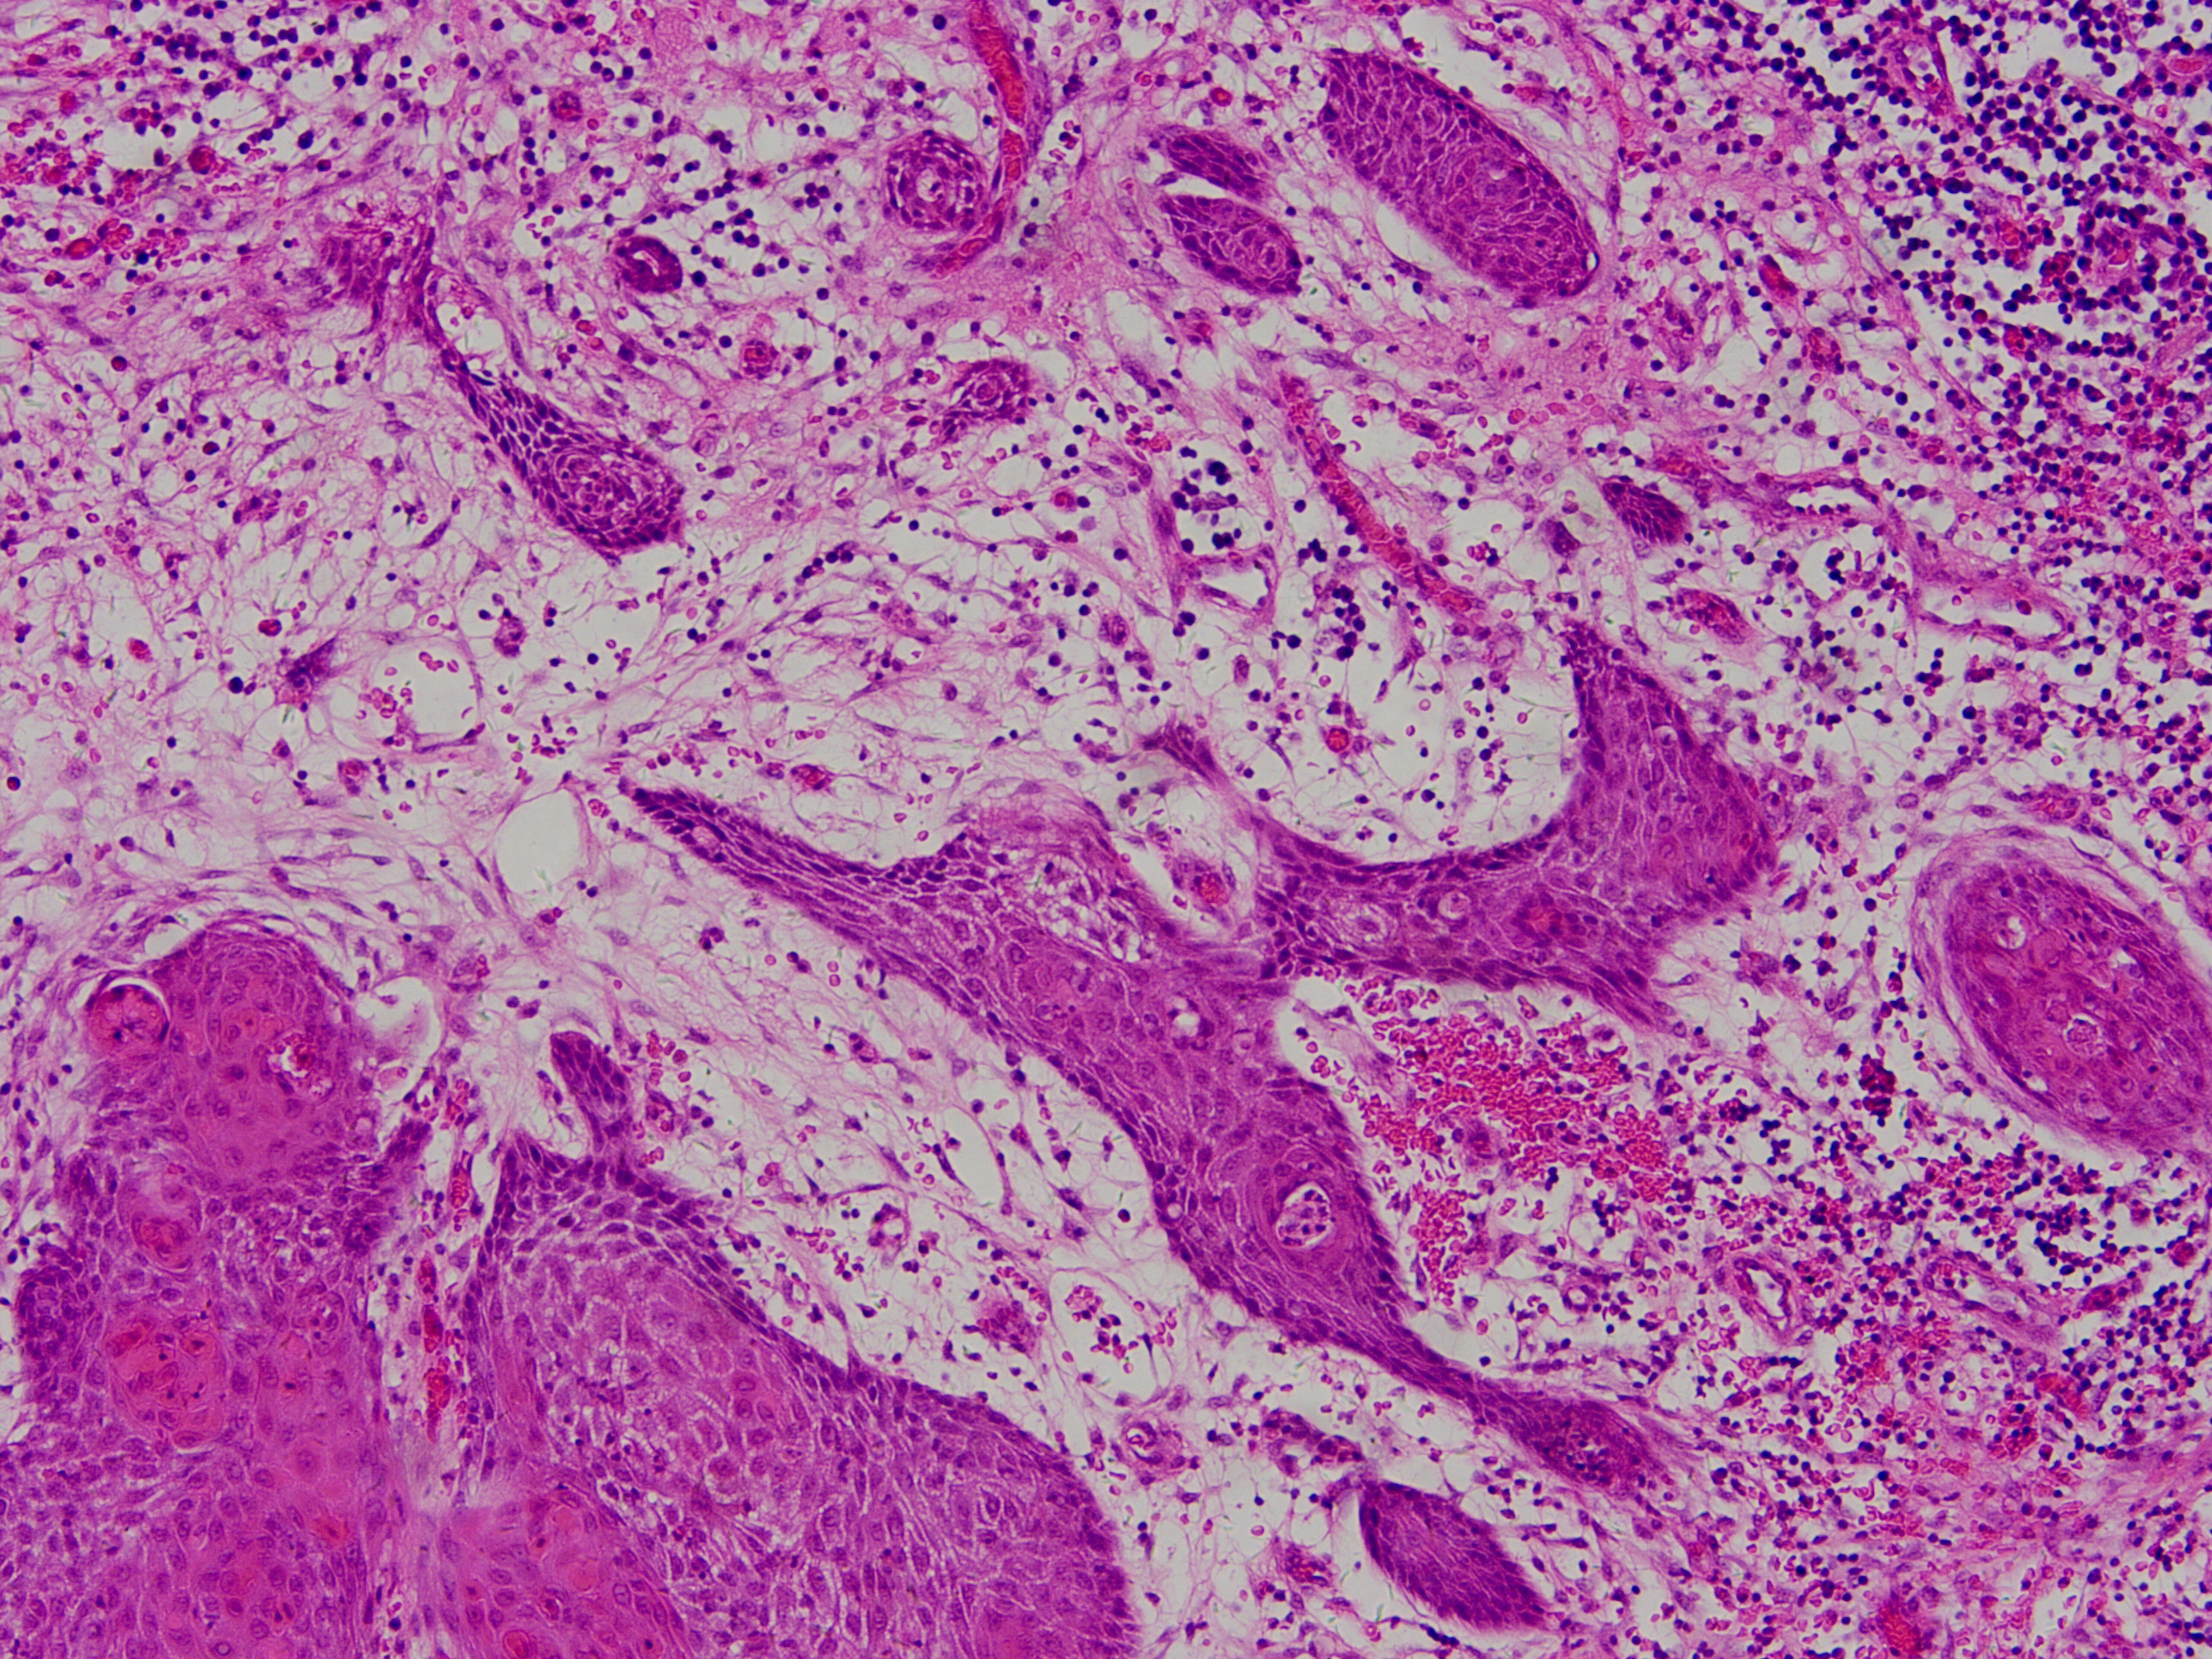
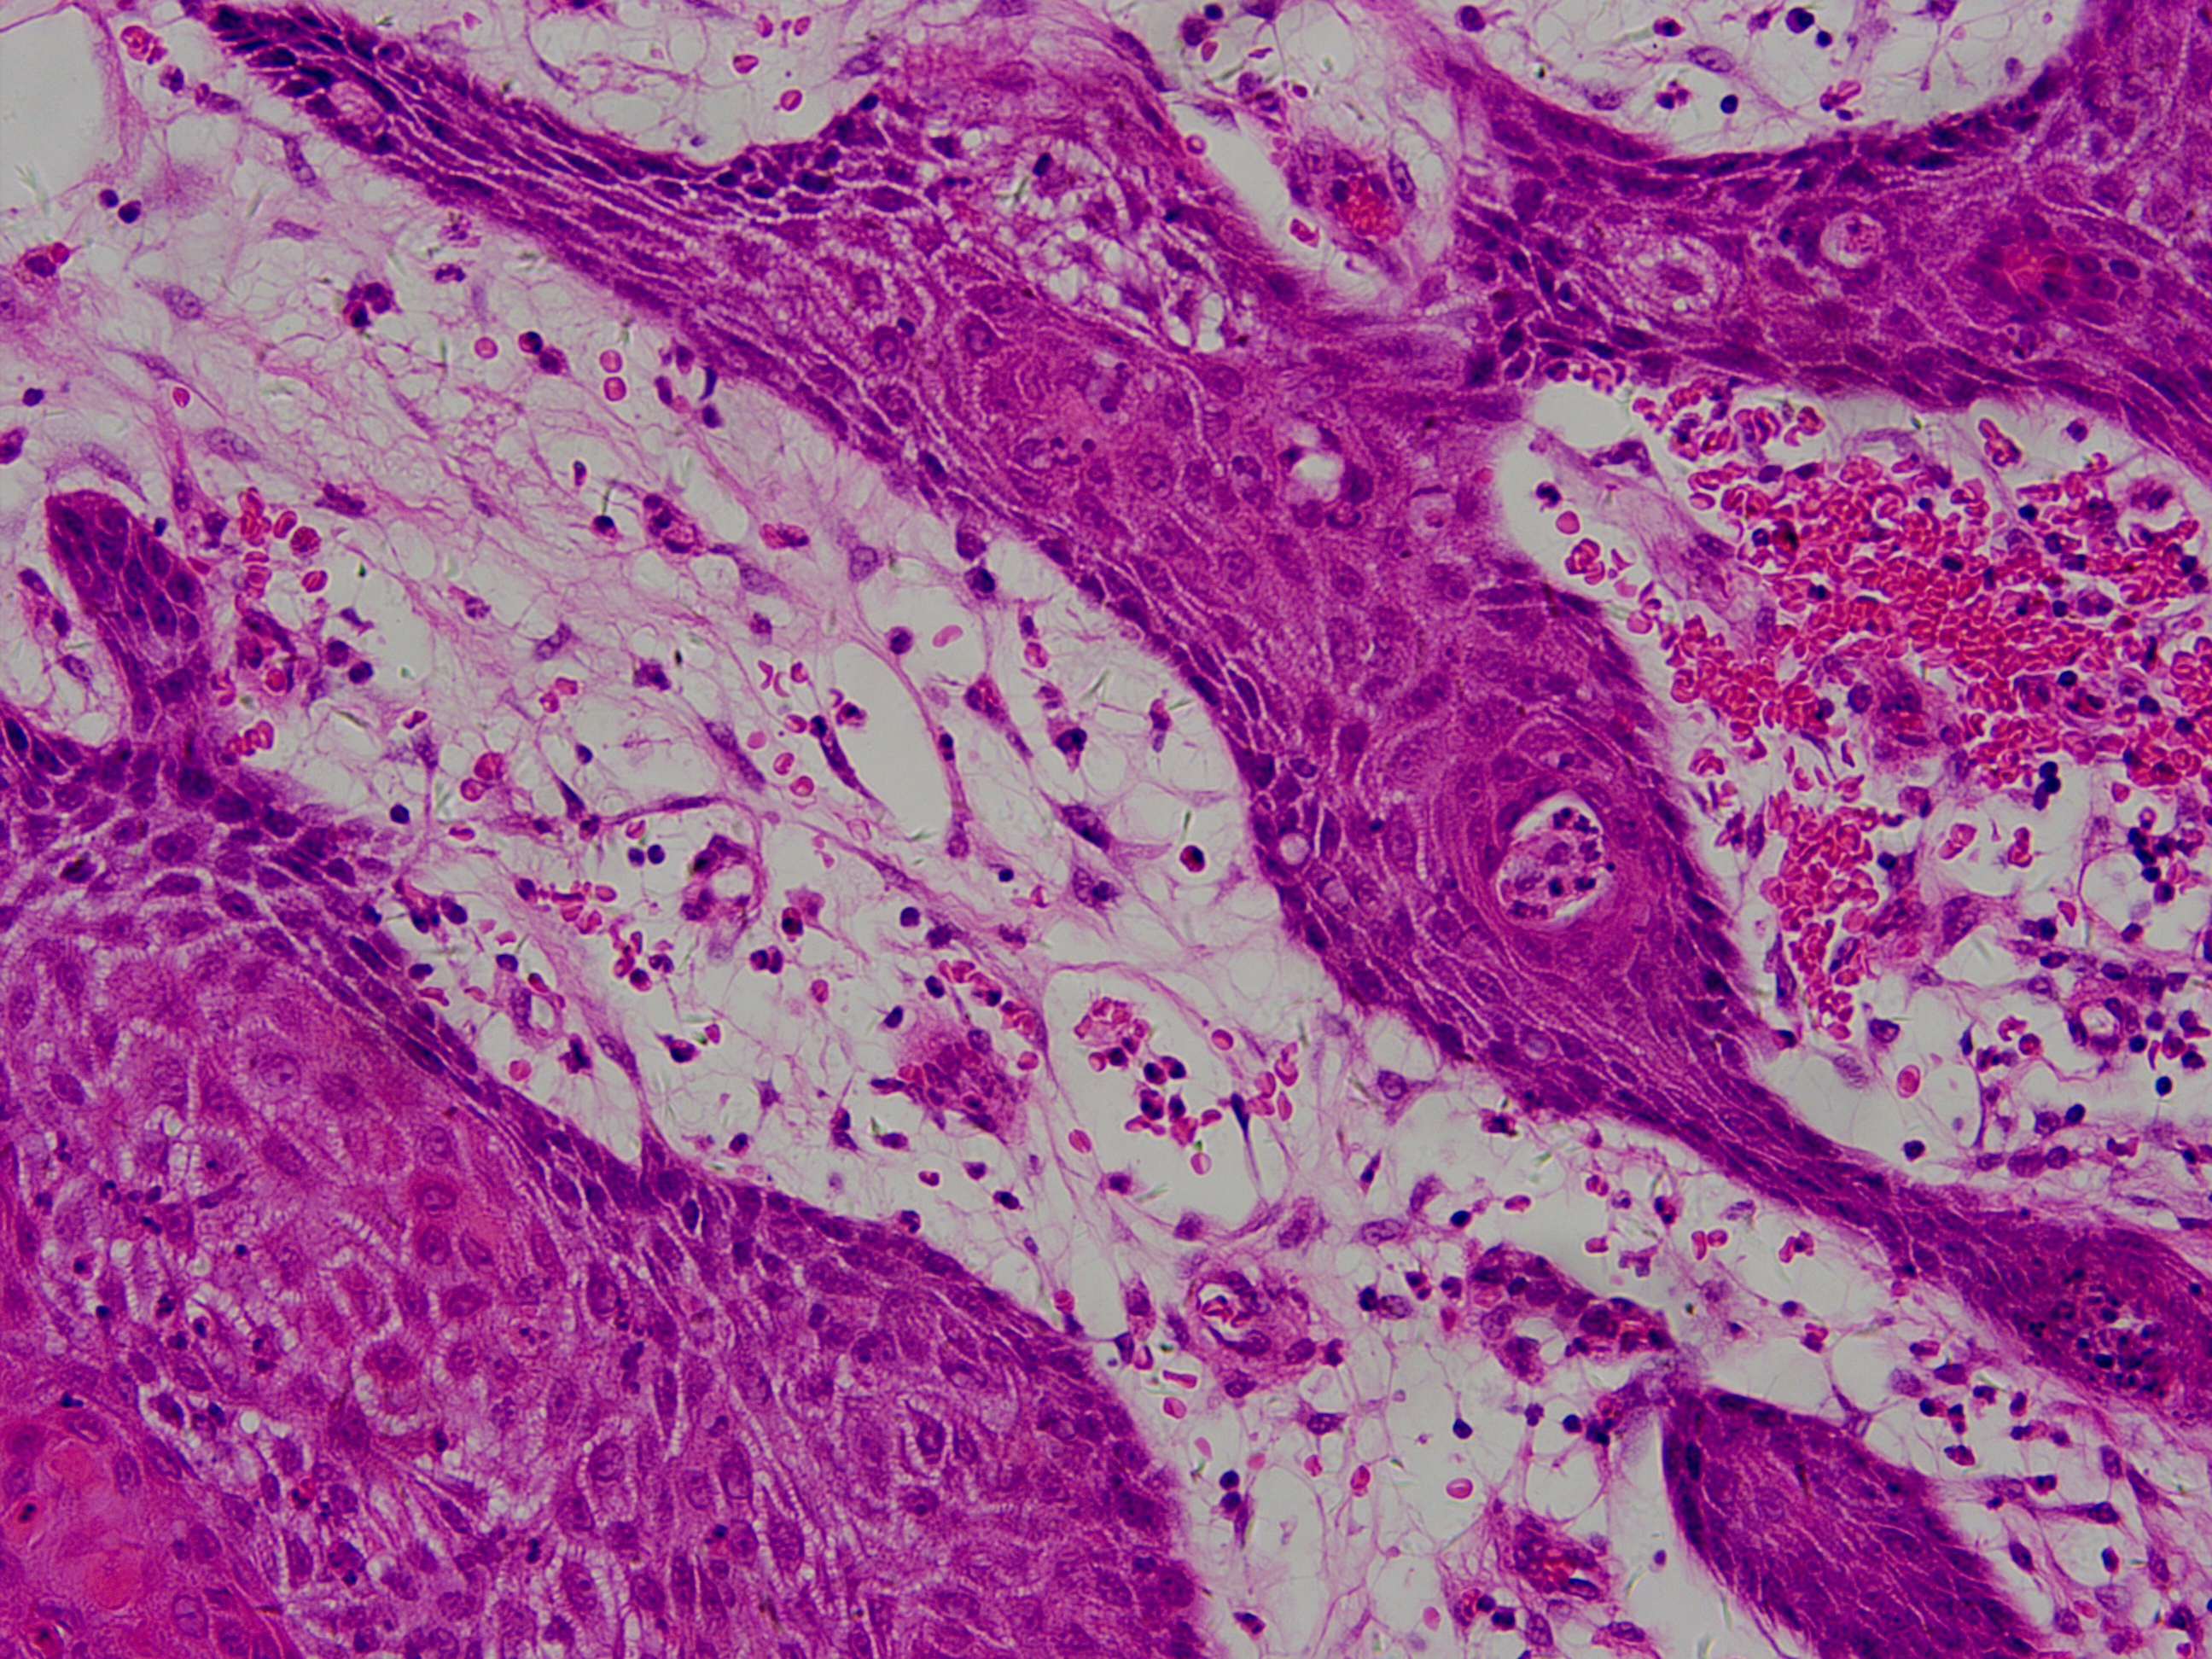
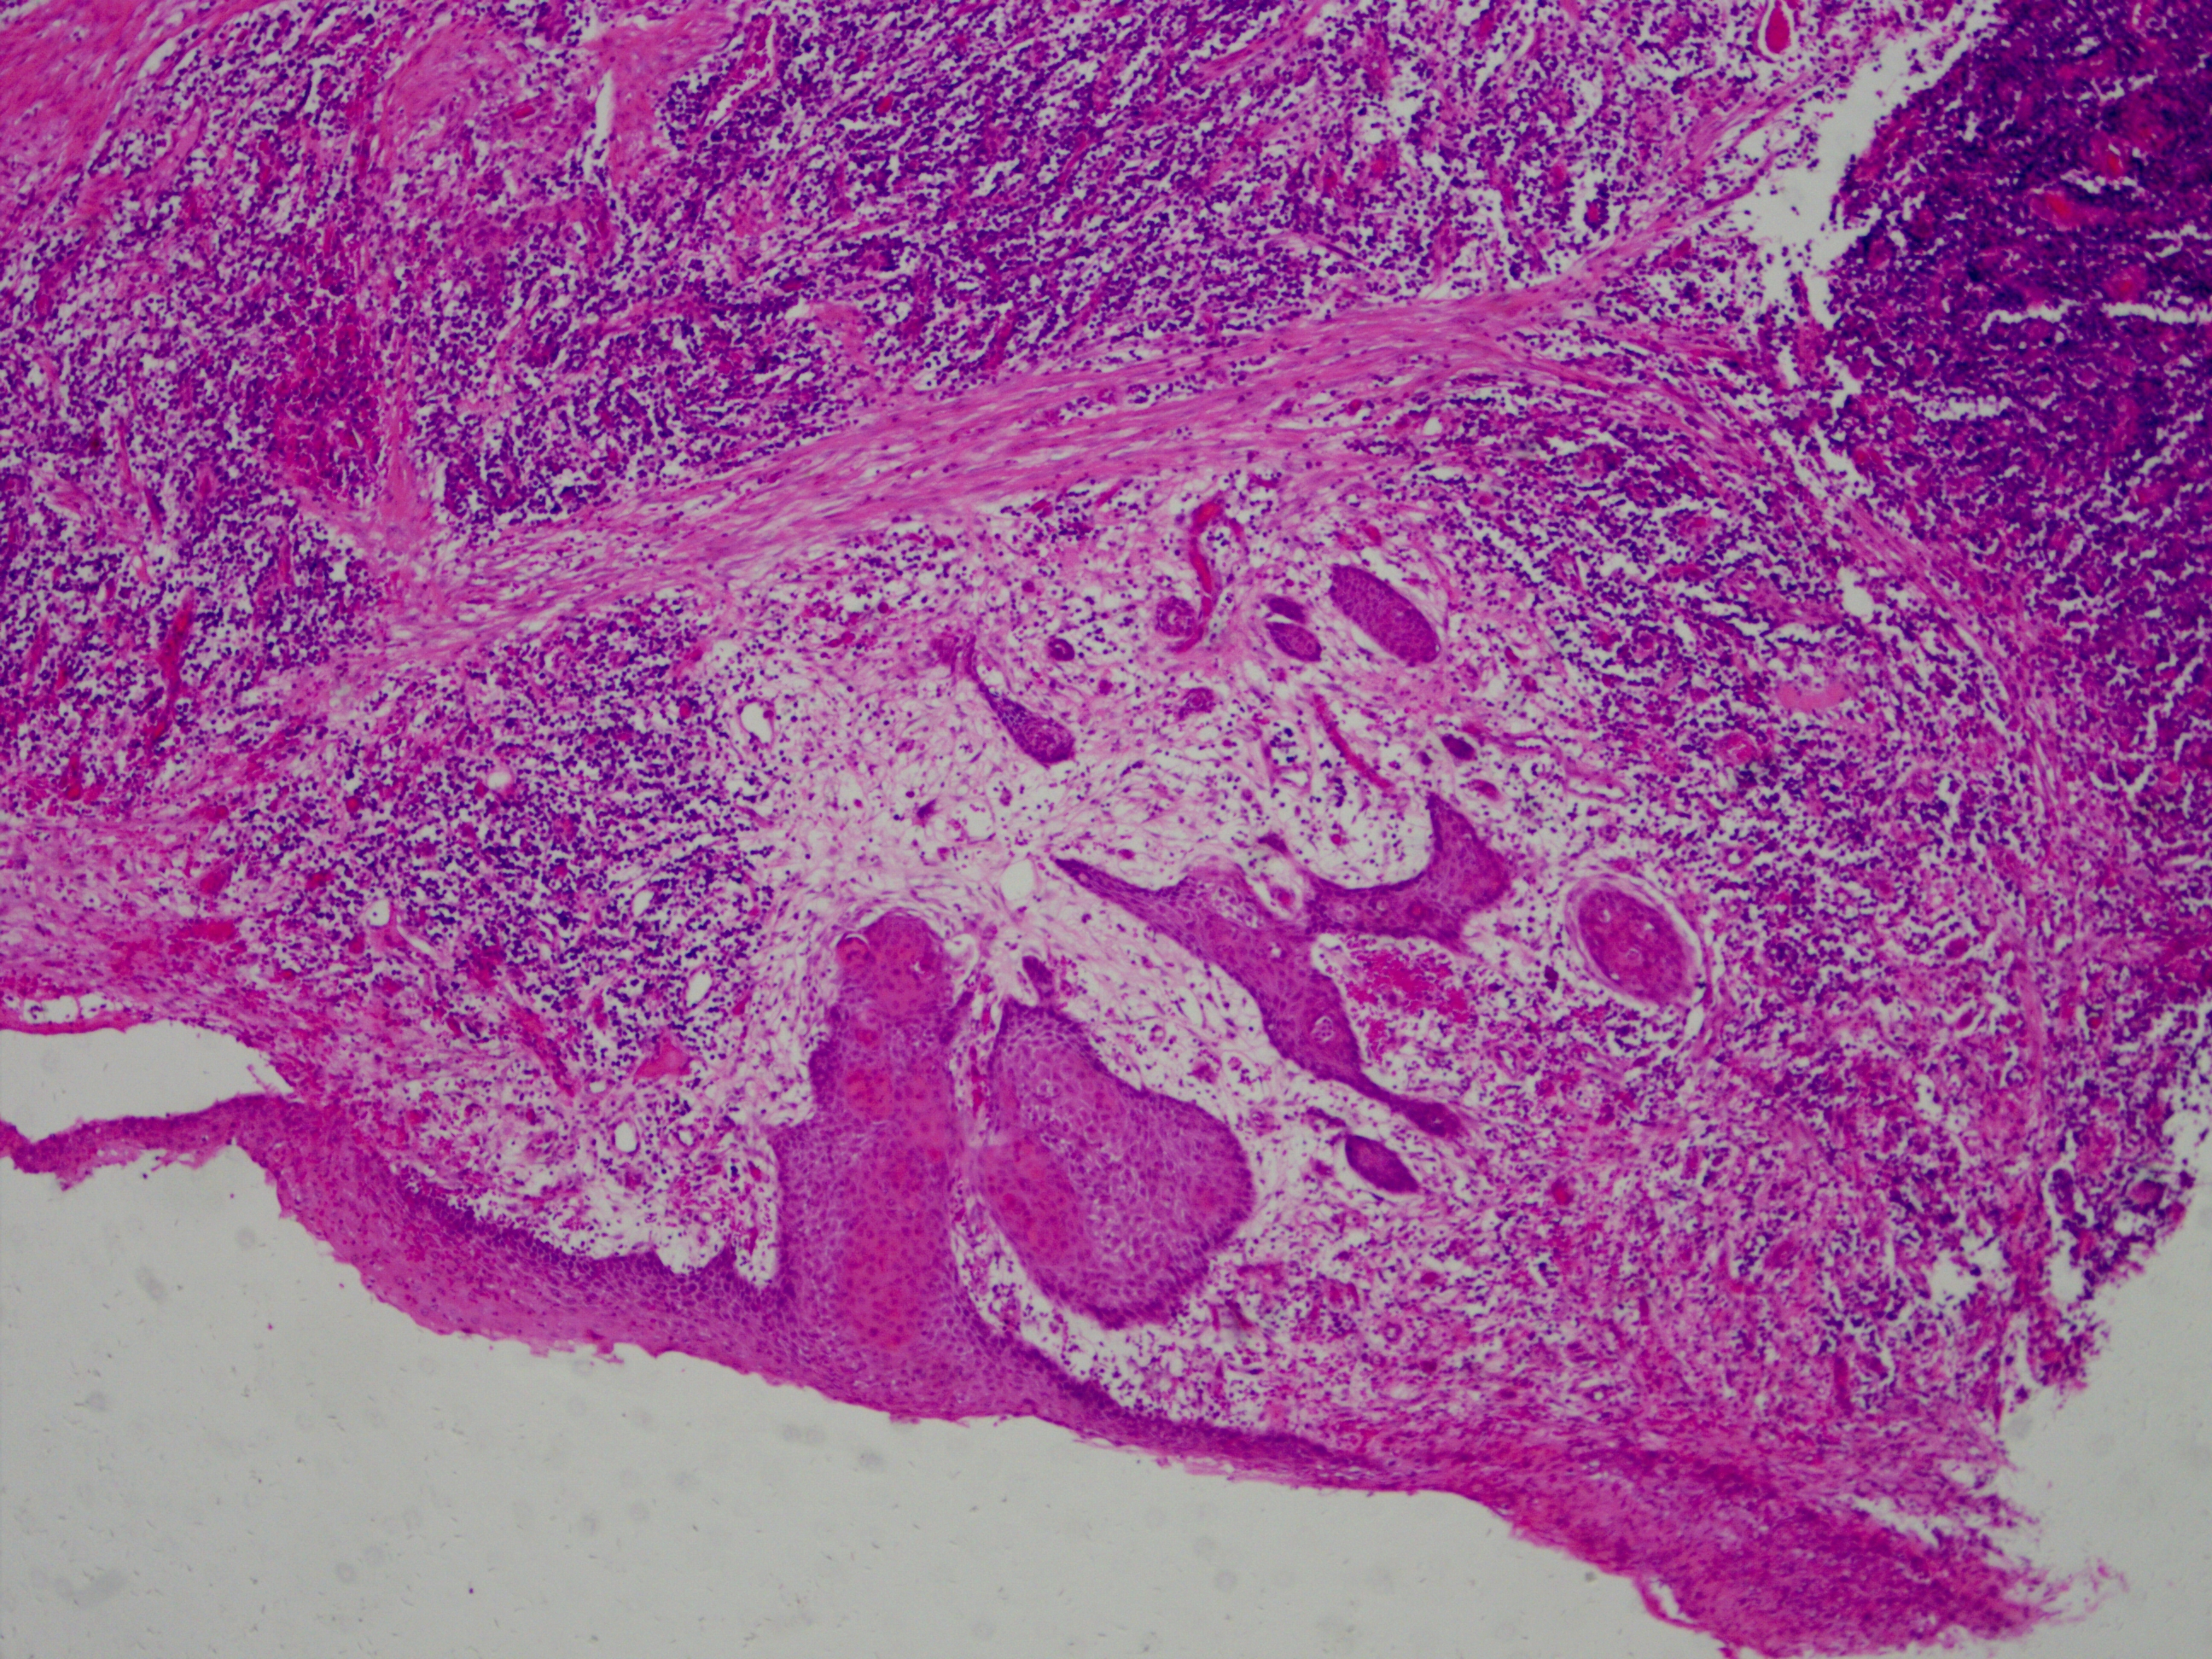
Histology of a lesion of the oropharynx or palate (H&E). The pathologist photographed the lesion at ×100, ×200 and ×40, in that order.
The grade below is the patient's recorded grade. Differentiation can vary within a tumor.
{"diagnosis": "squamous cell carcinoma", "differentiation": "moderately differentiated"}